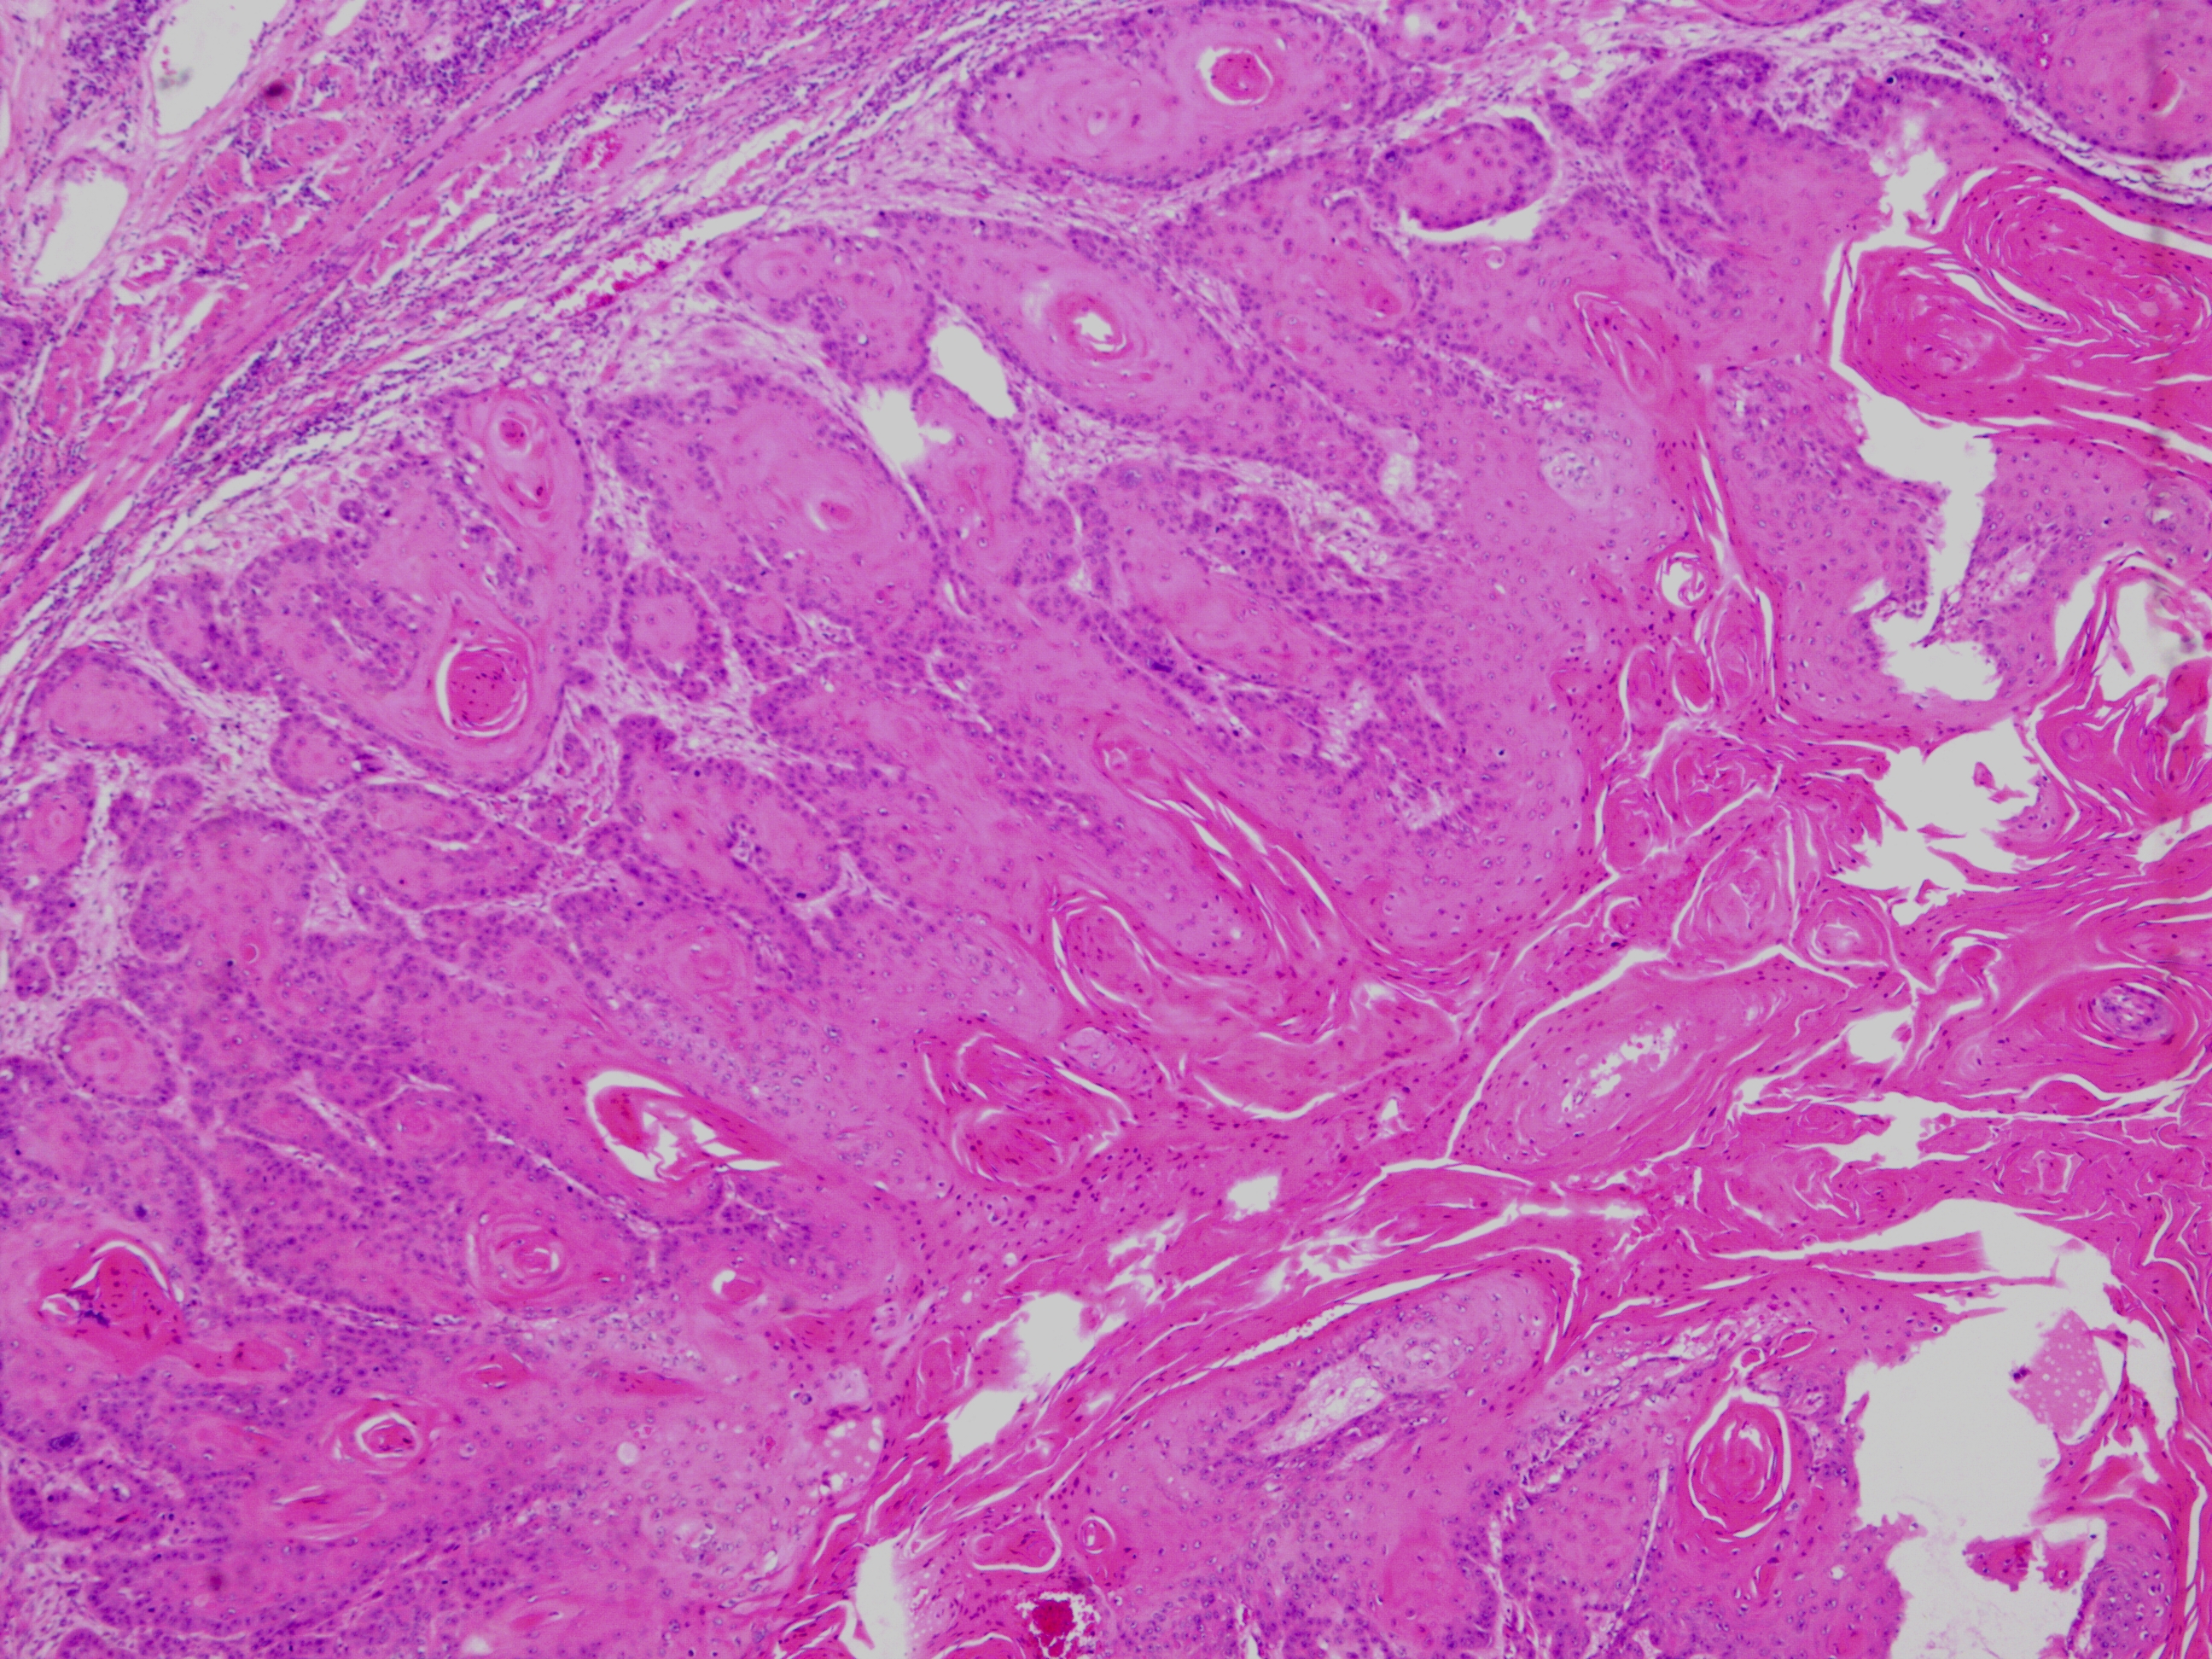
(H&E, 4x objective)
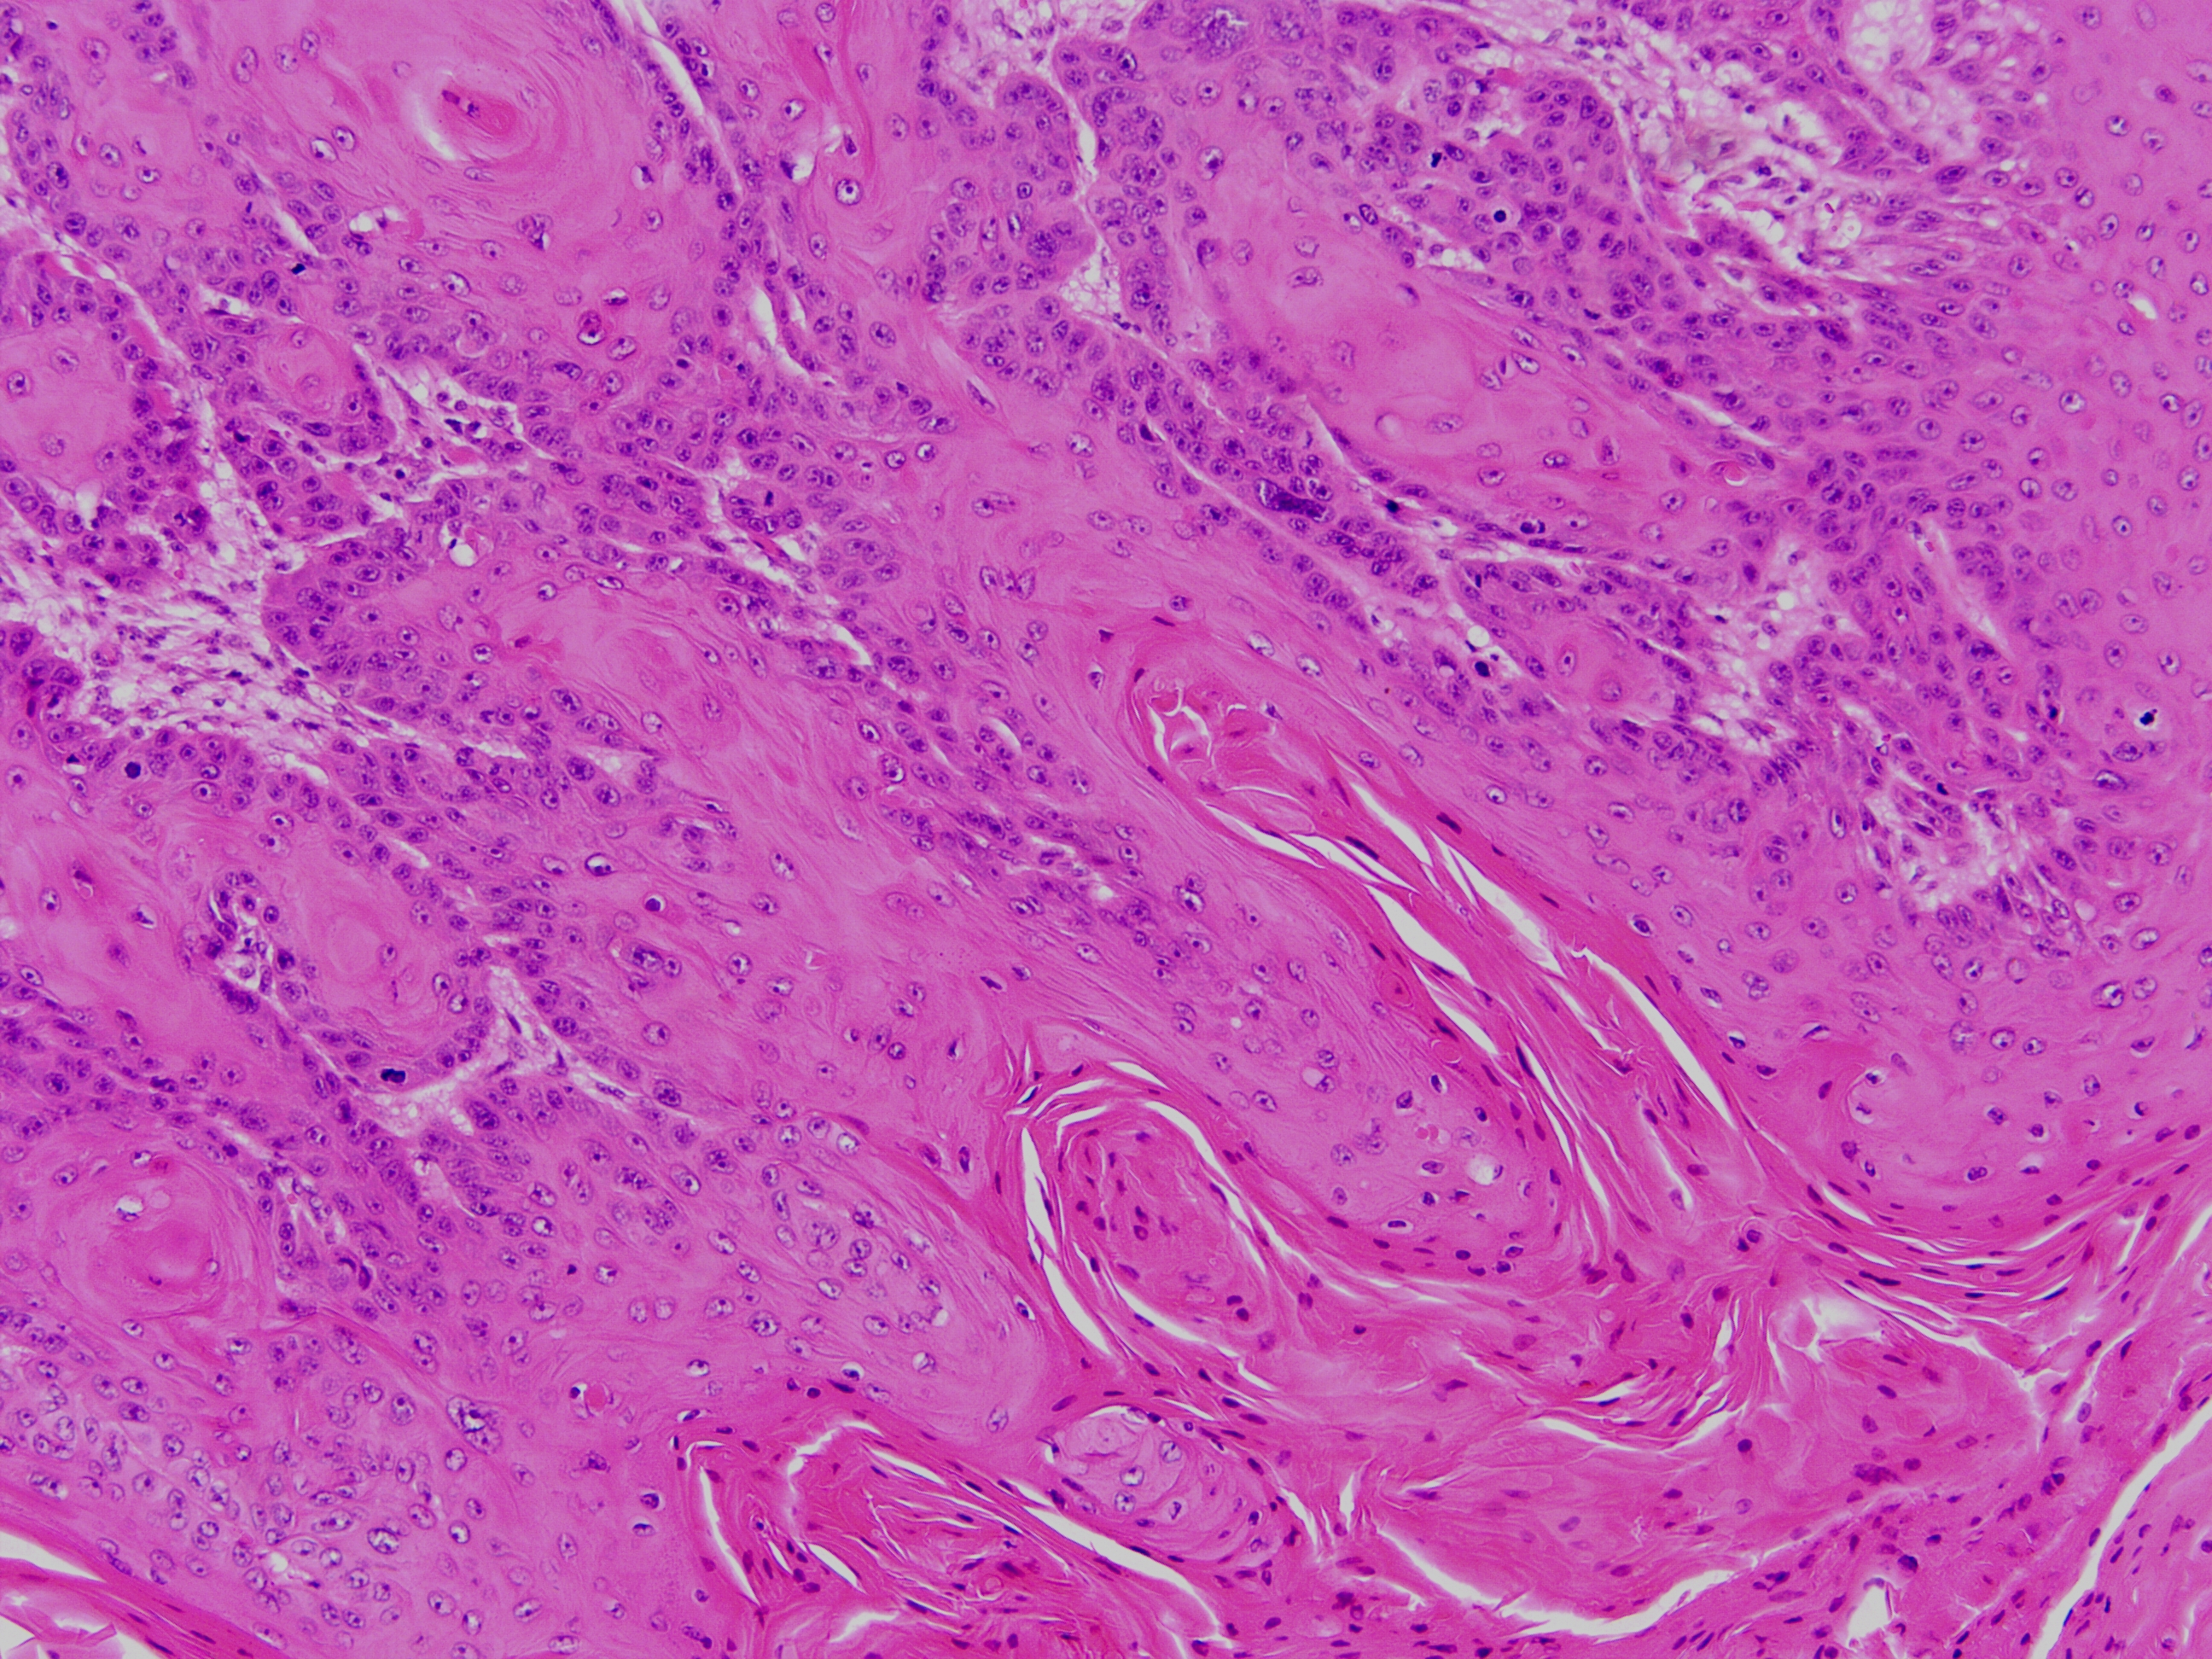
(H&E, 10x objective)
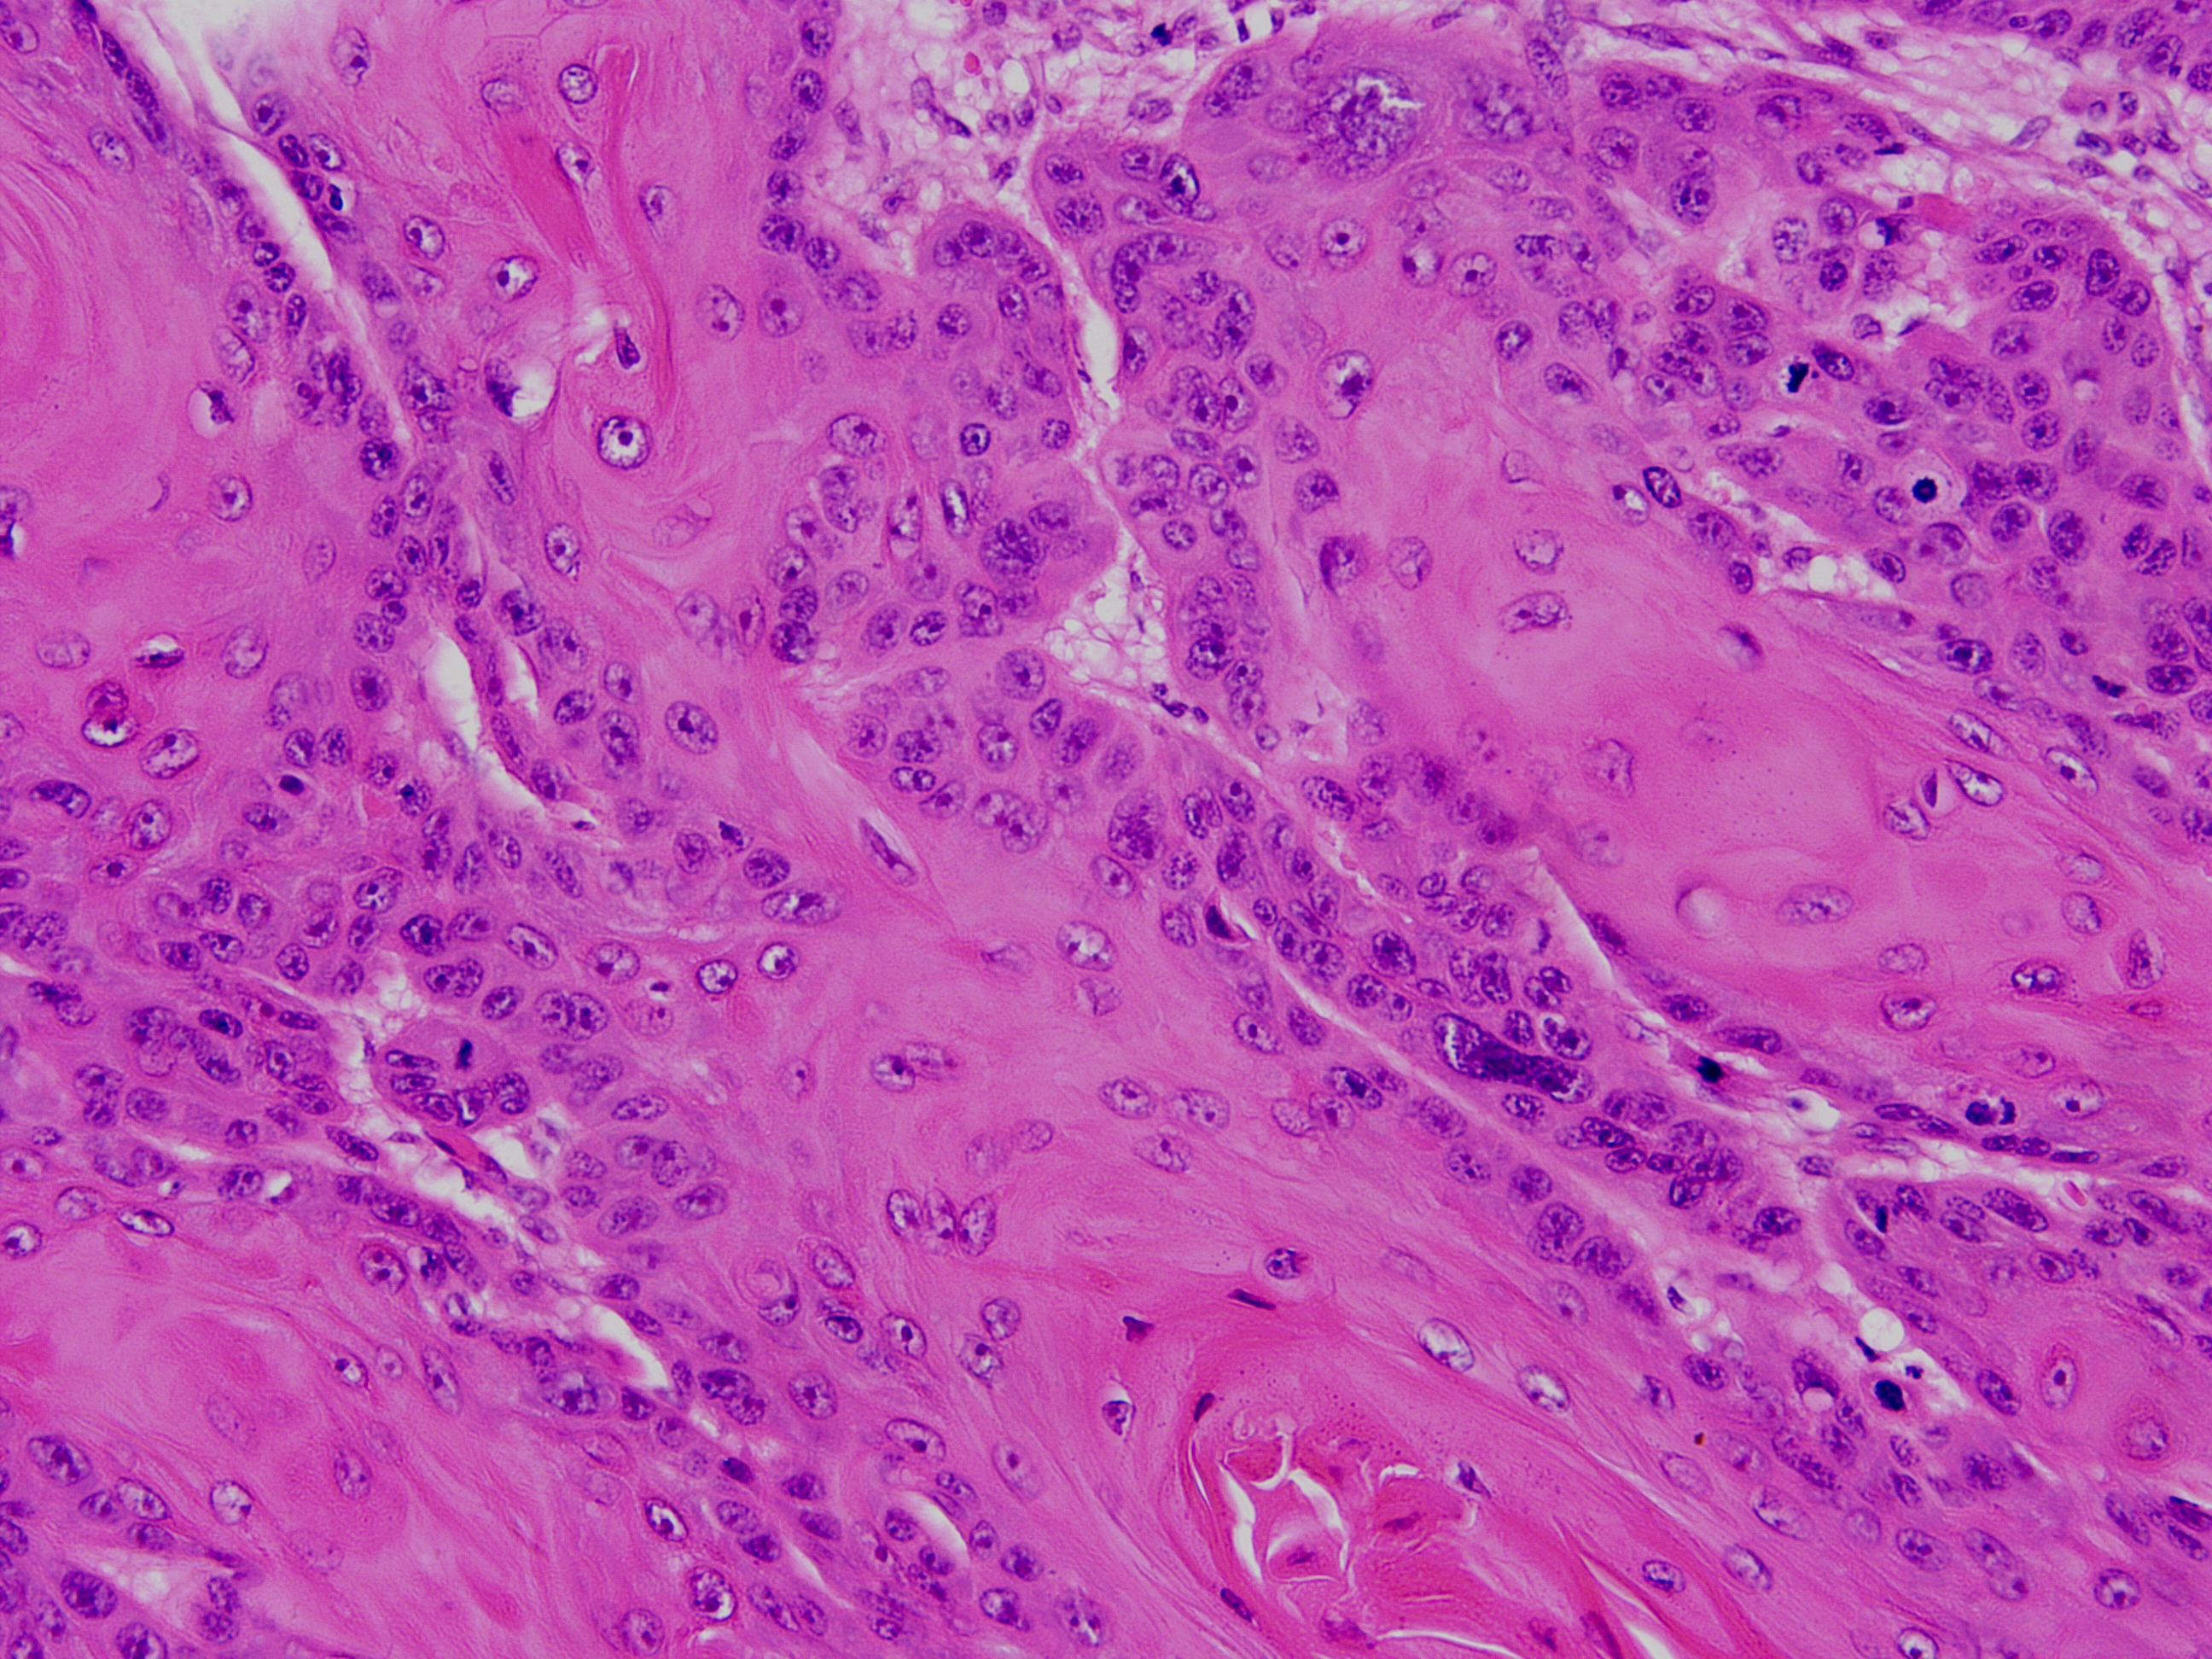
(H&E, 20x objective)
Paraffin section from the tongue, H&E: three microscope photos from the central part of the tumor.
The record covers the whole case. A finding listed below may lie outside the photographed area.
Pathology gave a diagnosis of squamous cell carcinoma, moderately differentiated. The record notes regional lymph node metastasis. No evidence of intravascular tumor emboli or perineural invasion (PNI) is recorded. The resection margin was recorded as negative.